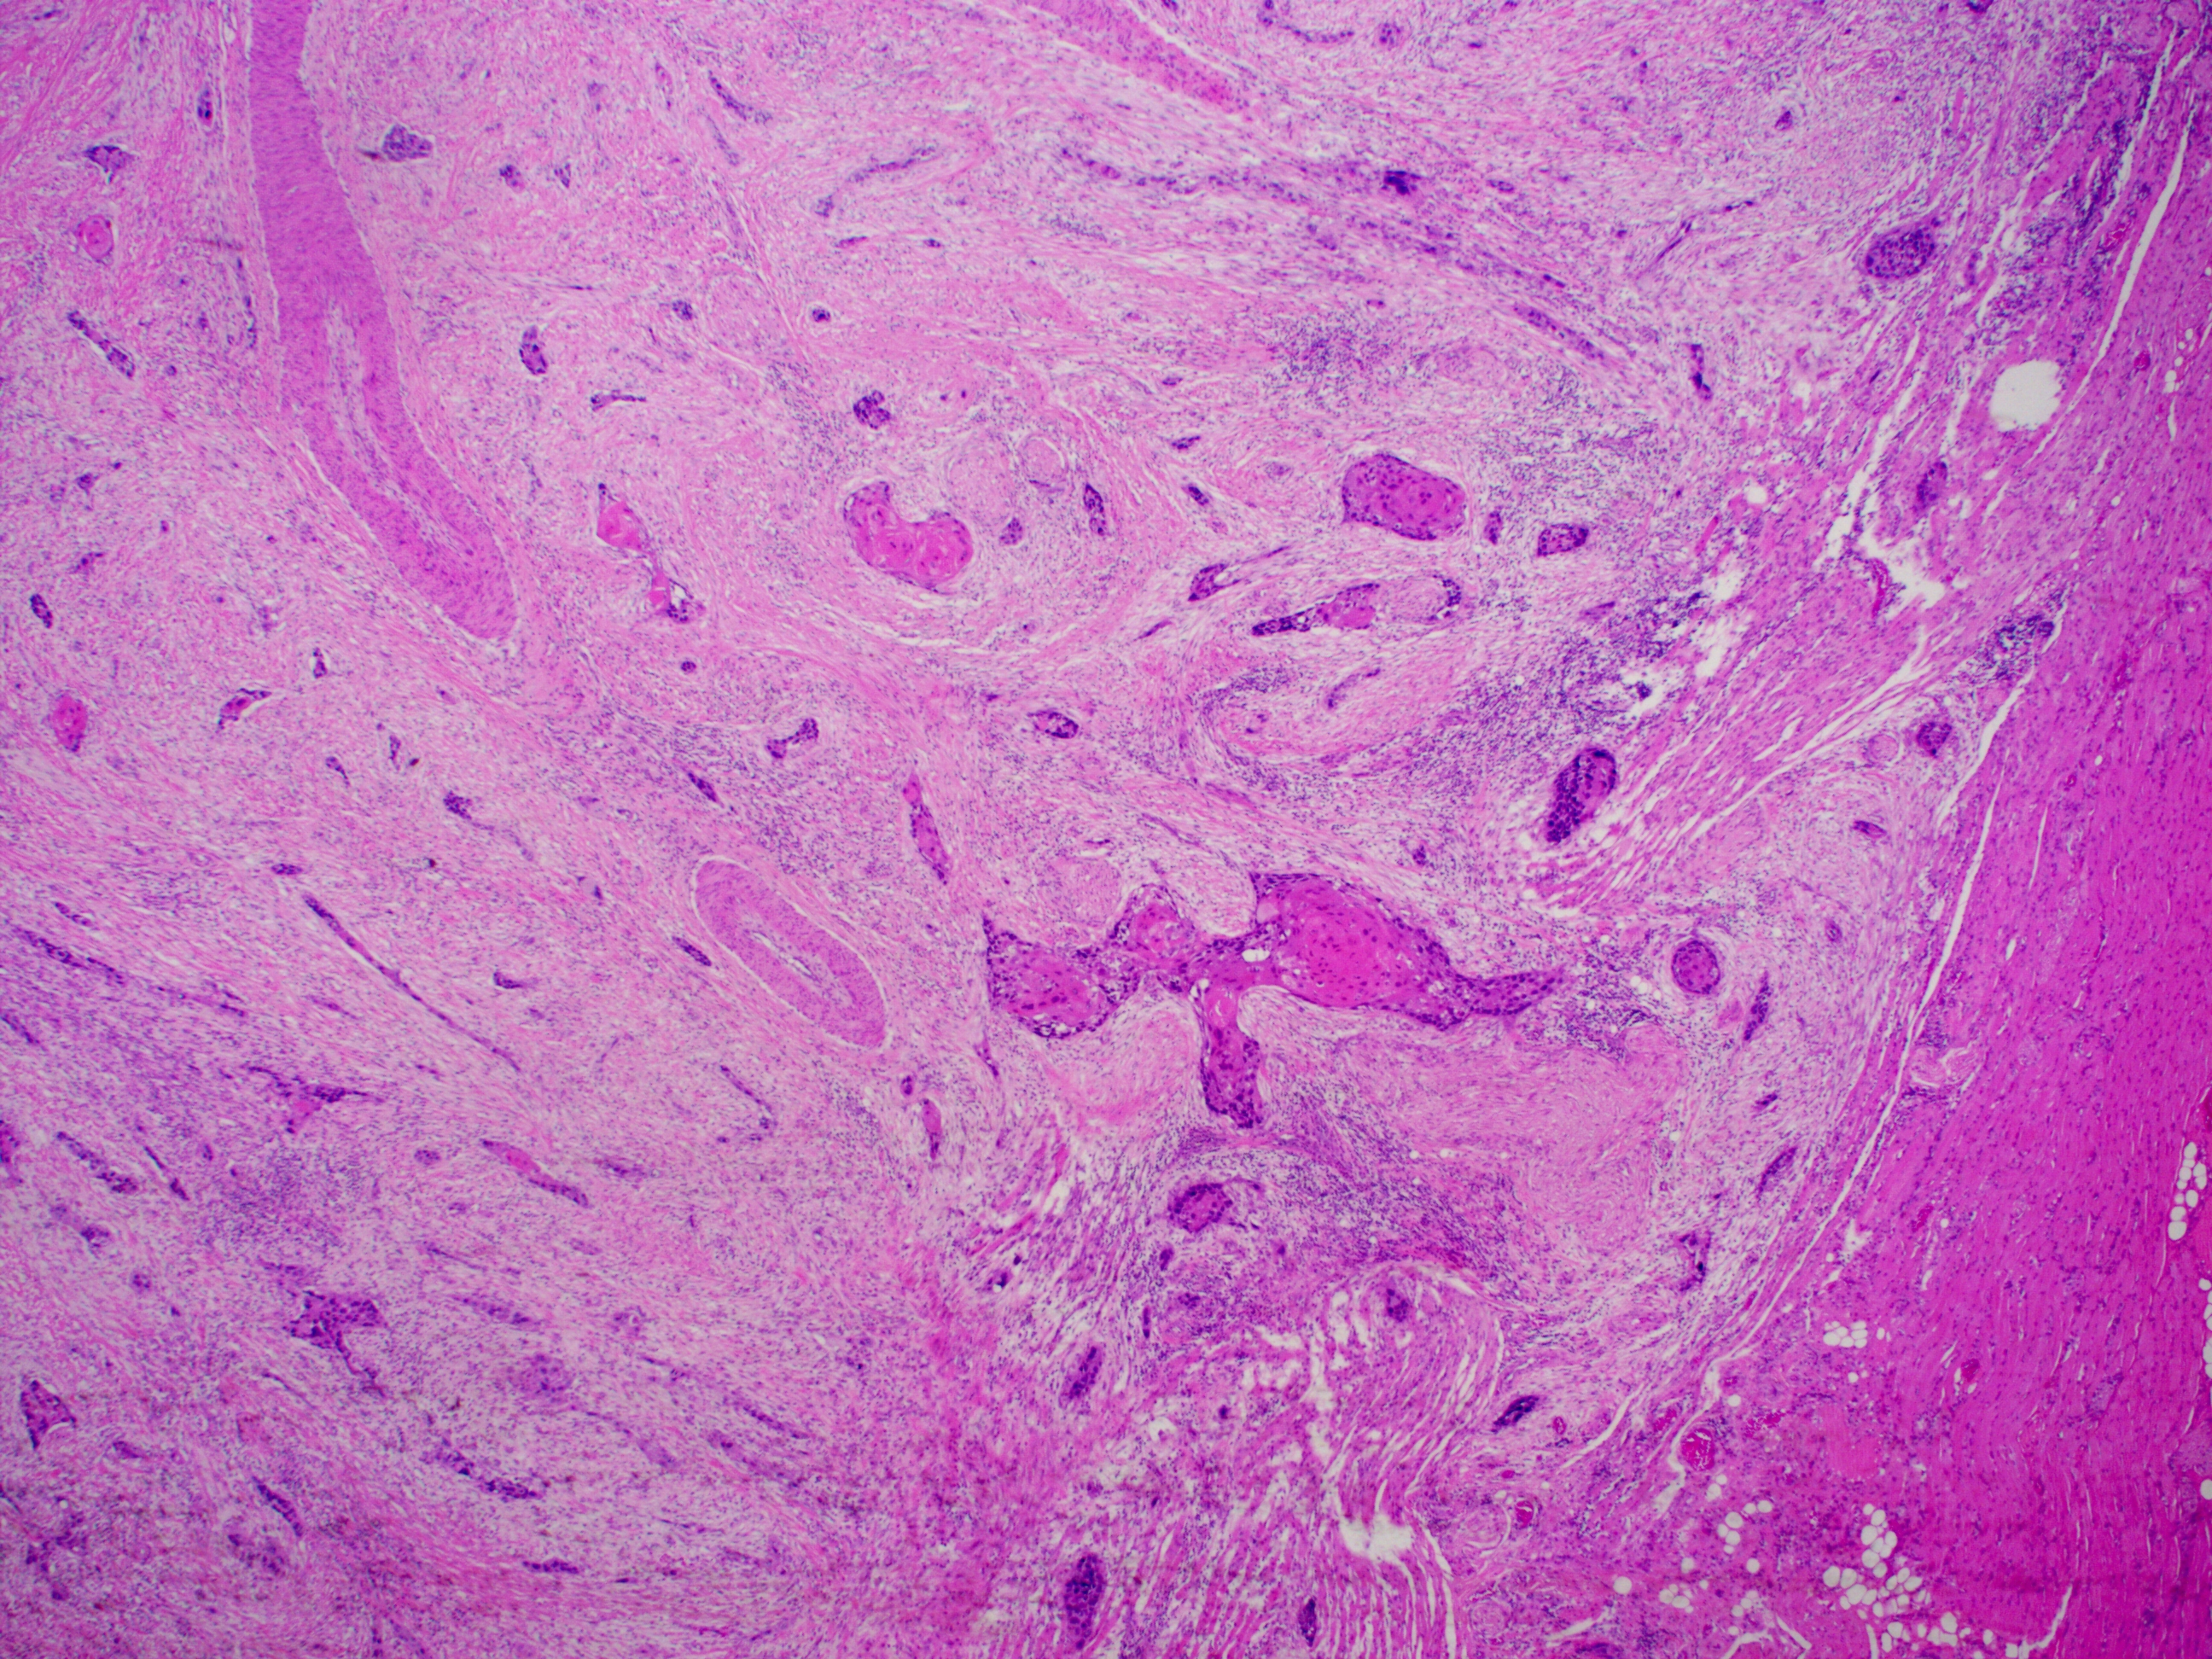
View 1: ×20.
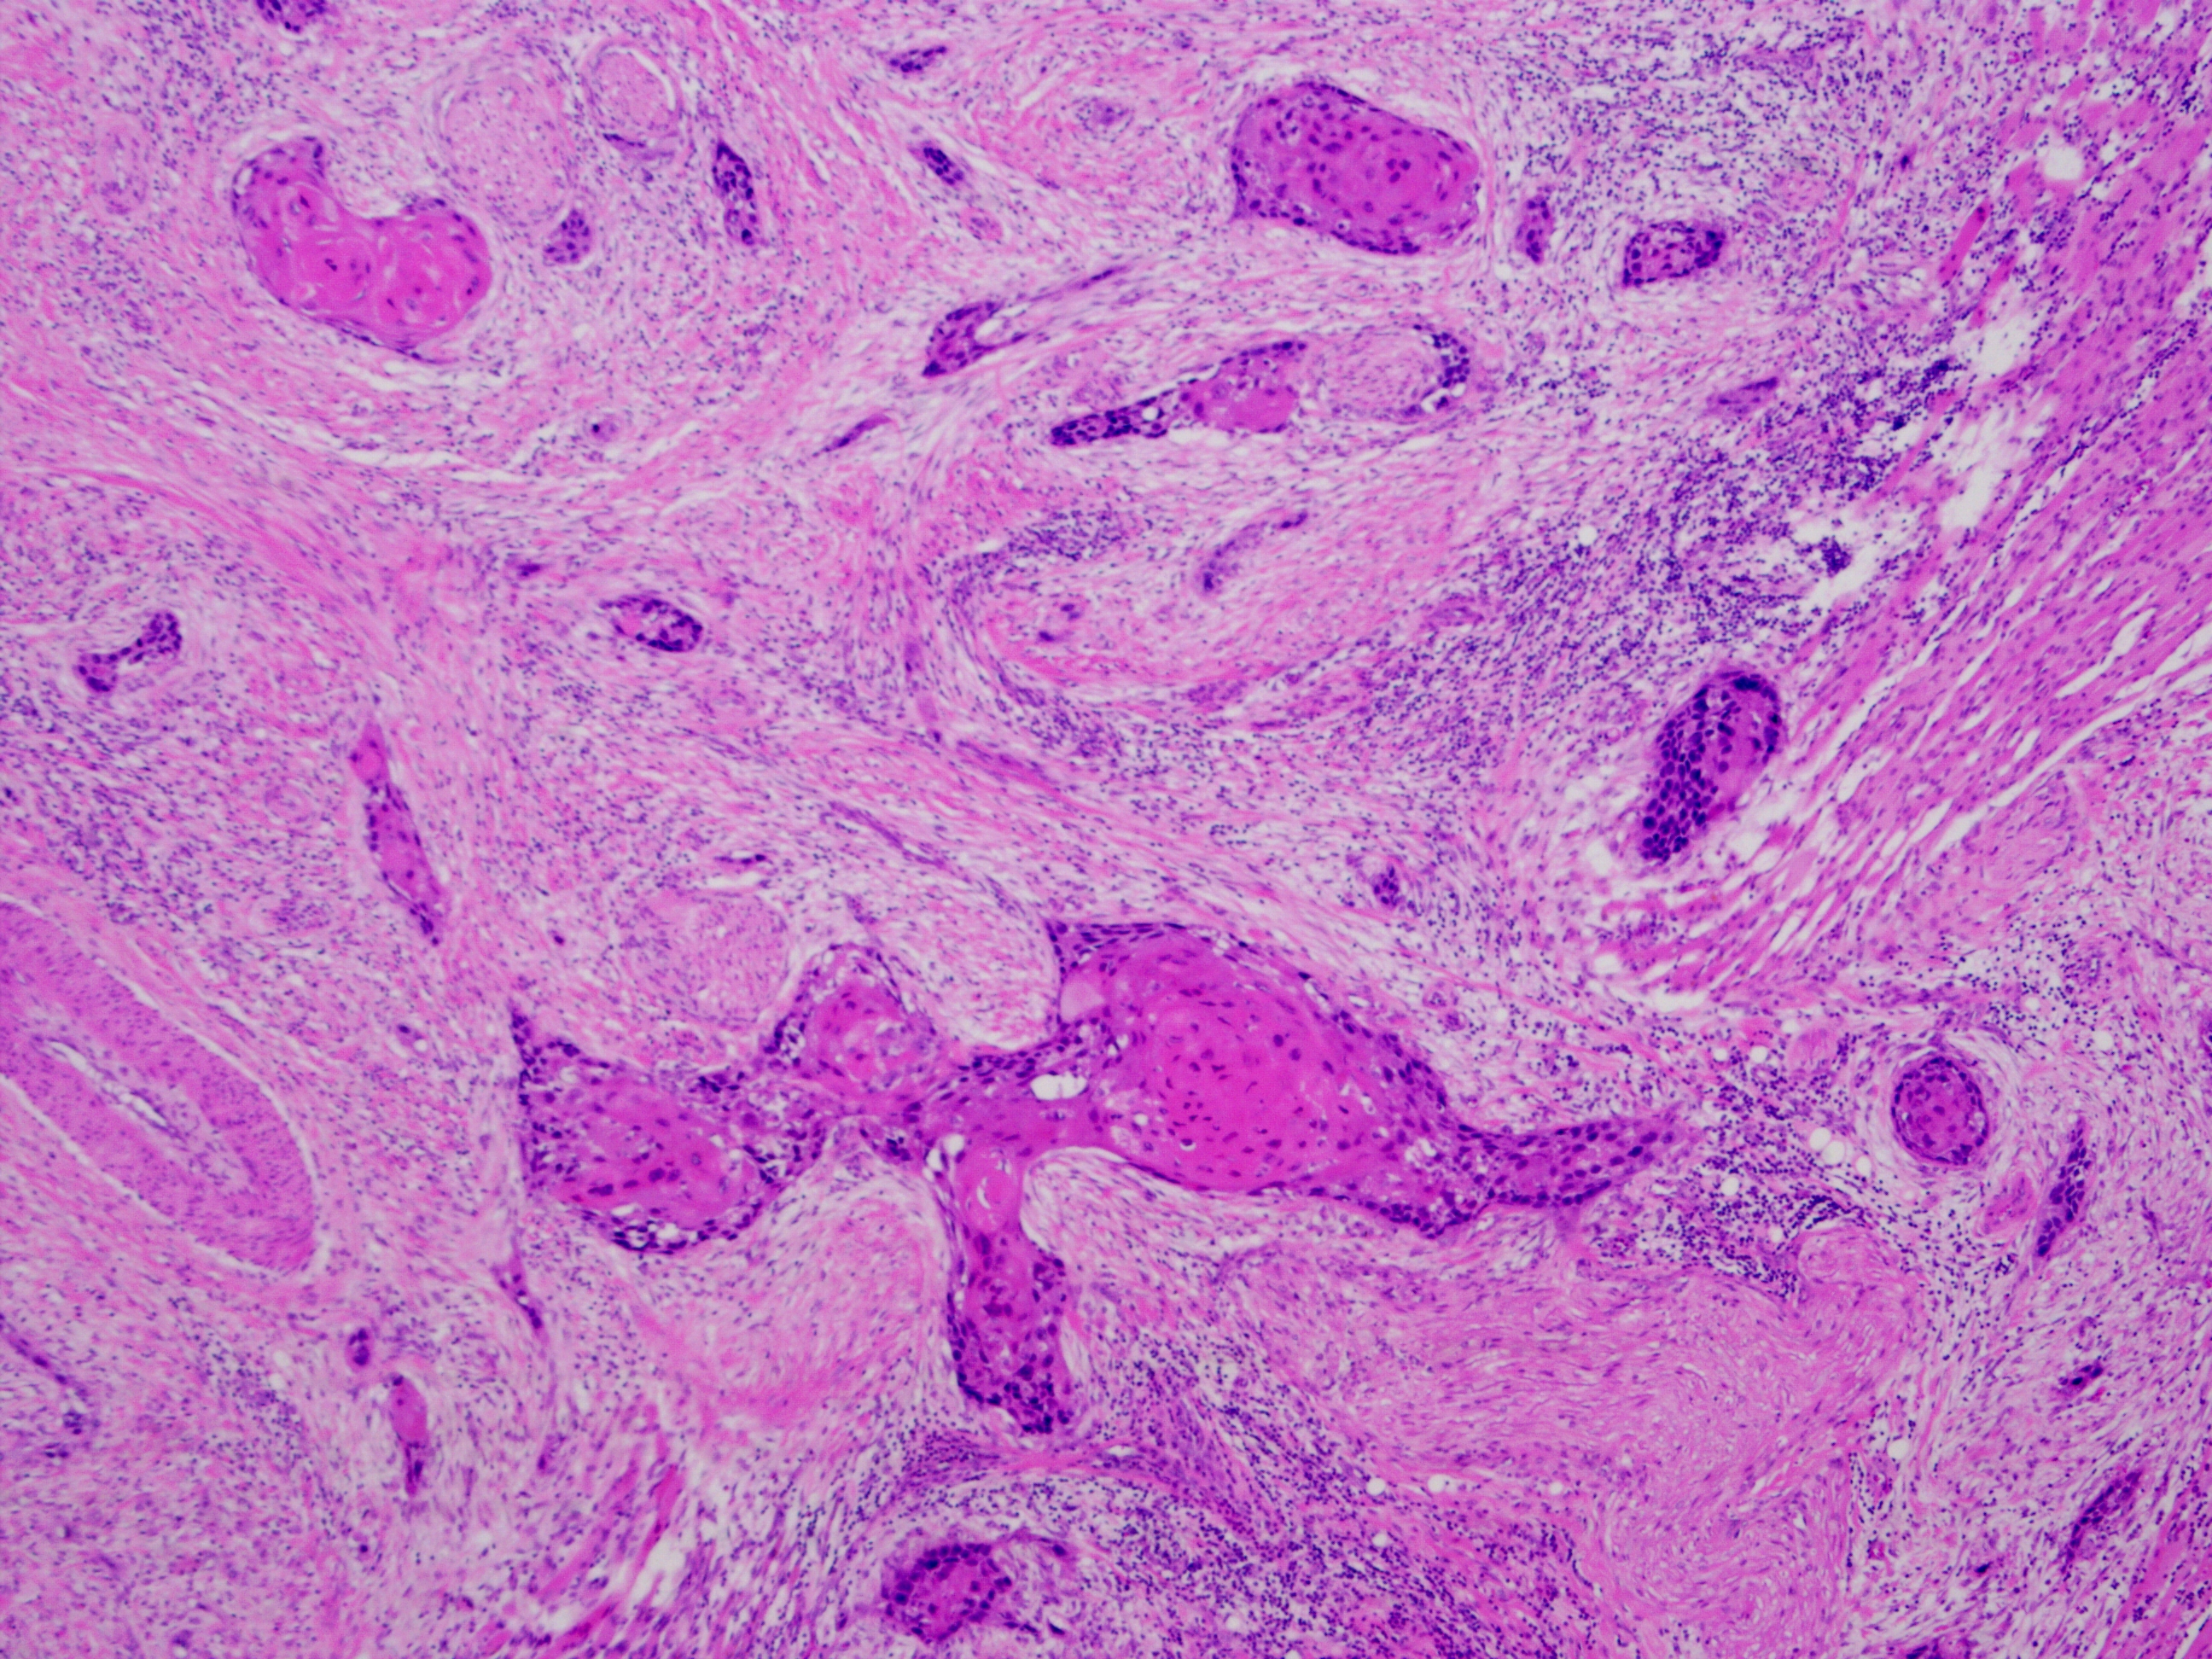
View 2: ×40.
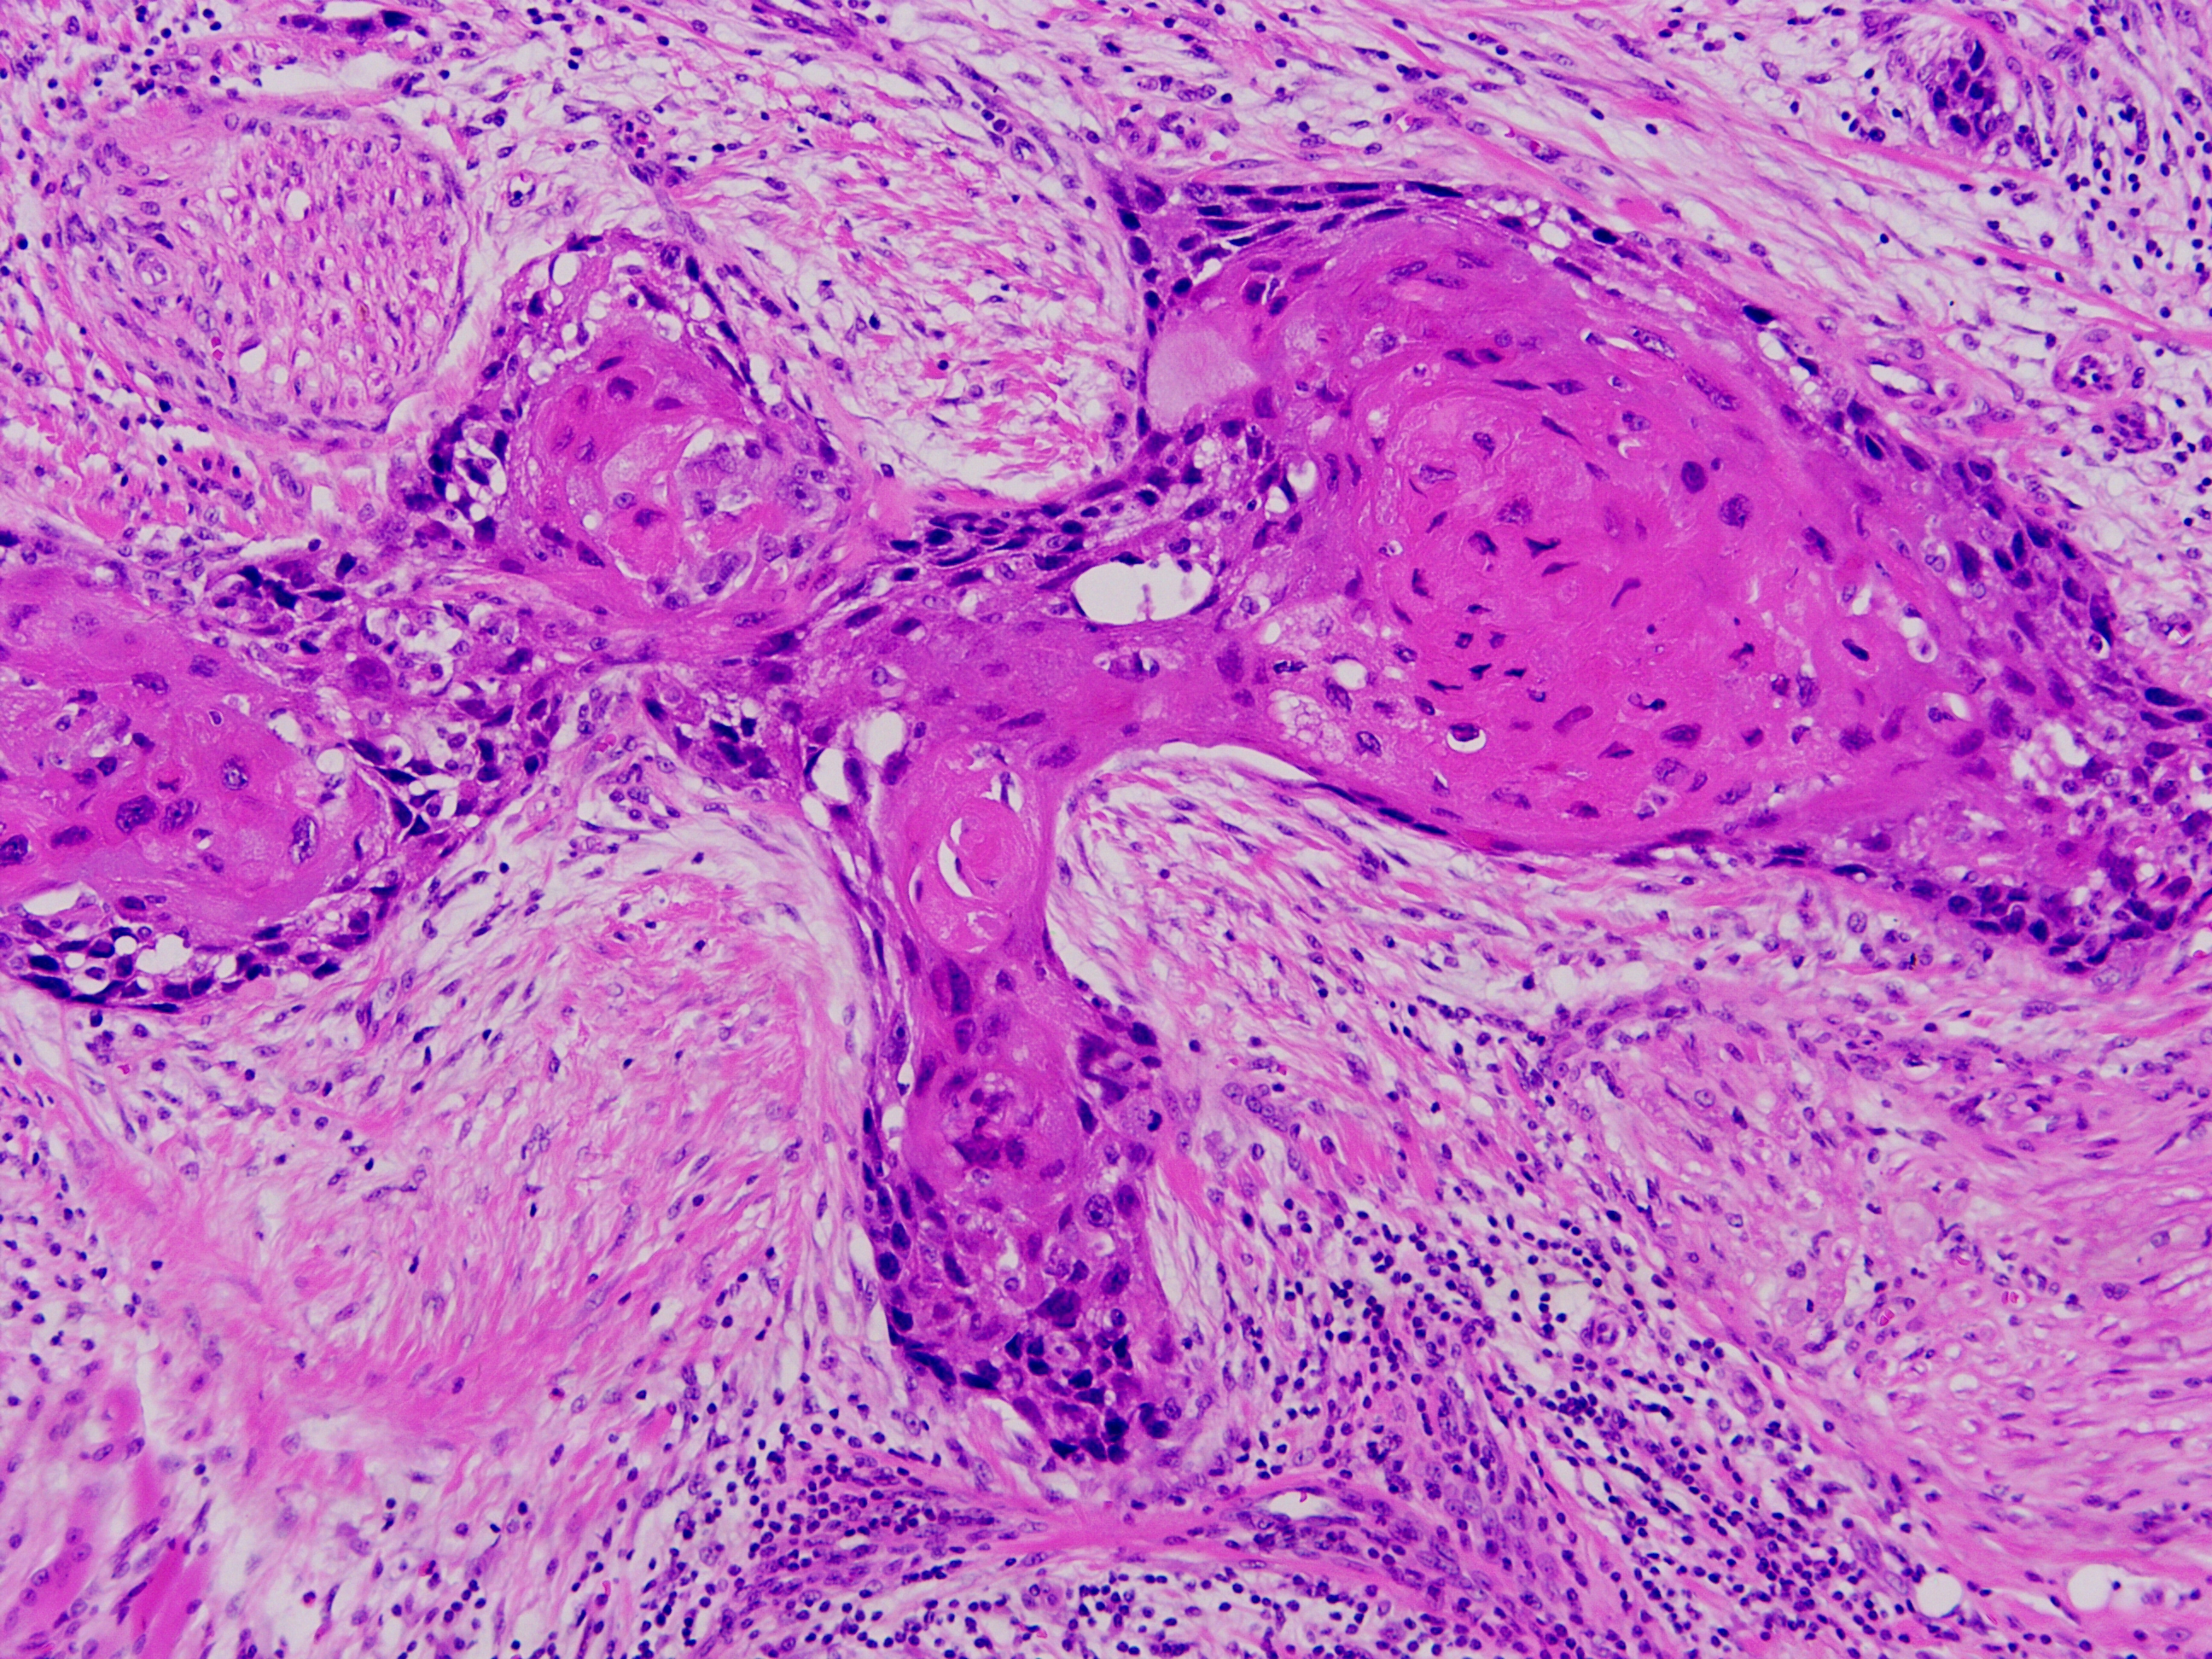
View 3: ×100.
Histology of a lesion of the tongue (H&E). The pathologist photographed the lesion.
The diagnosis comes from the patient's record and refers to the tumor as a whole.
Pathology gave a diagnosis of squamous cell carcinoma (SCC).